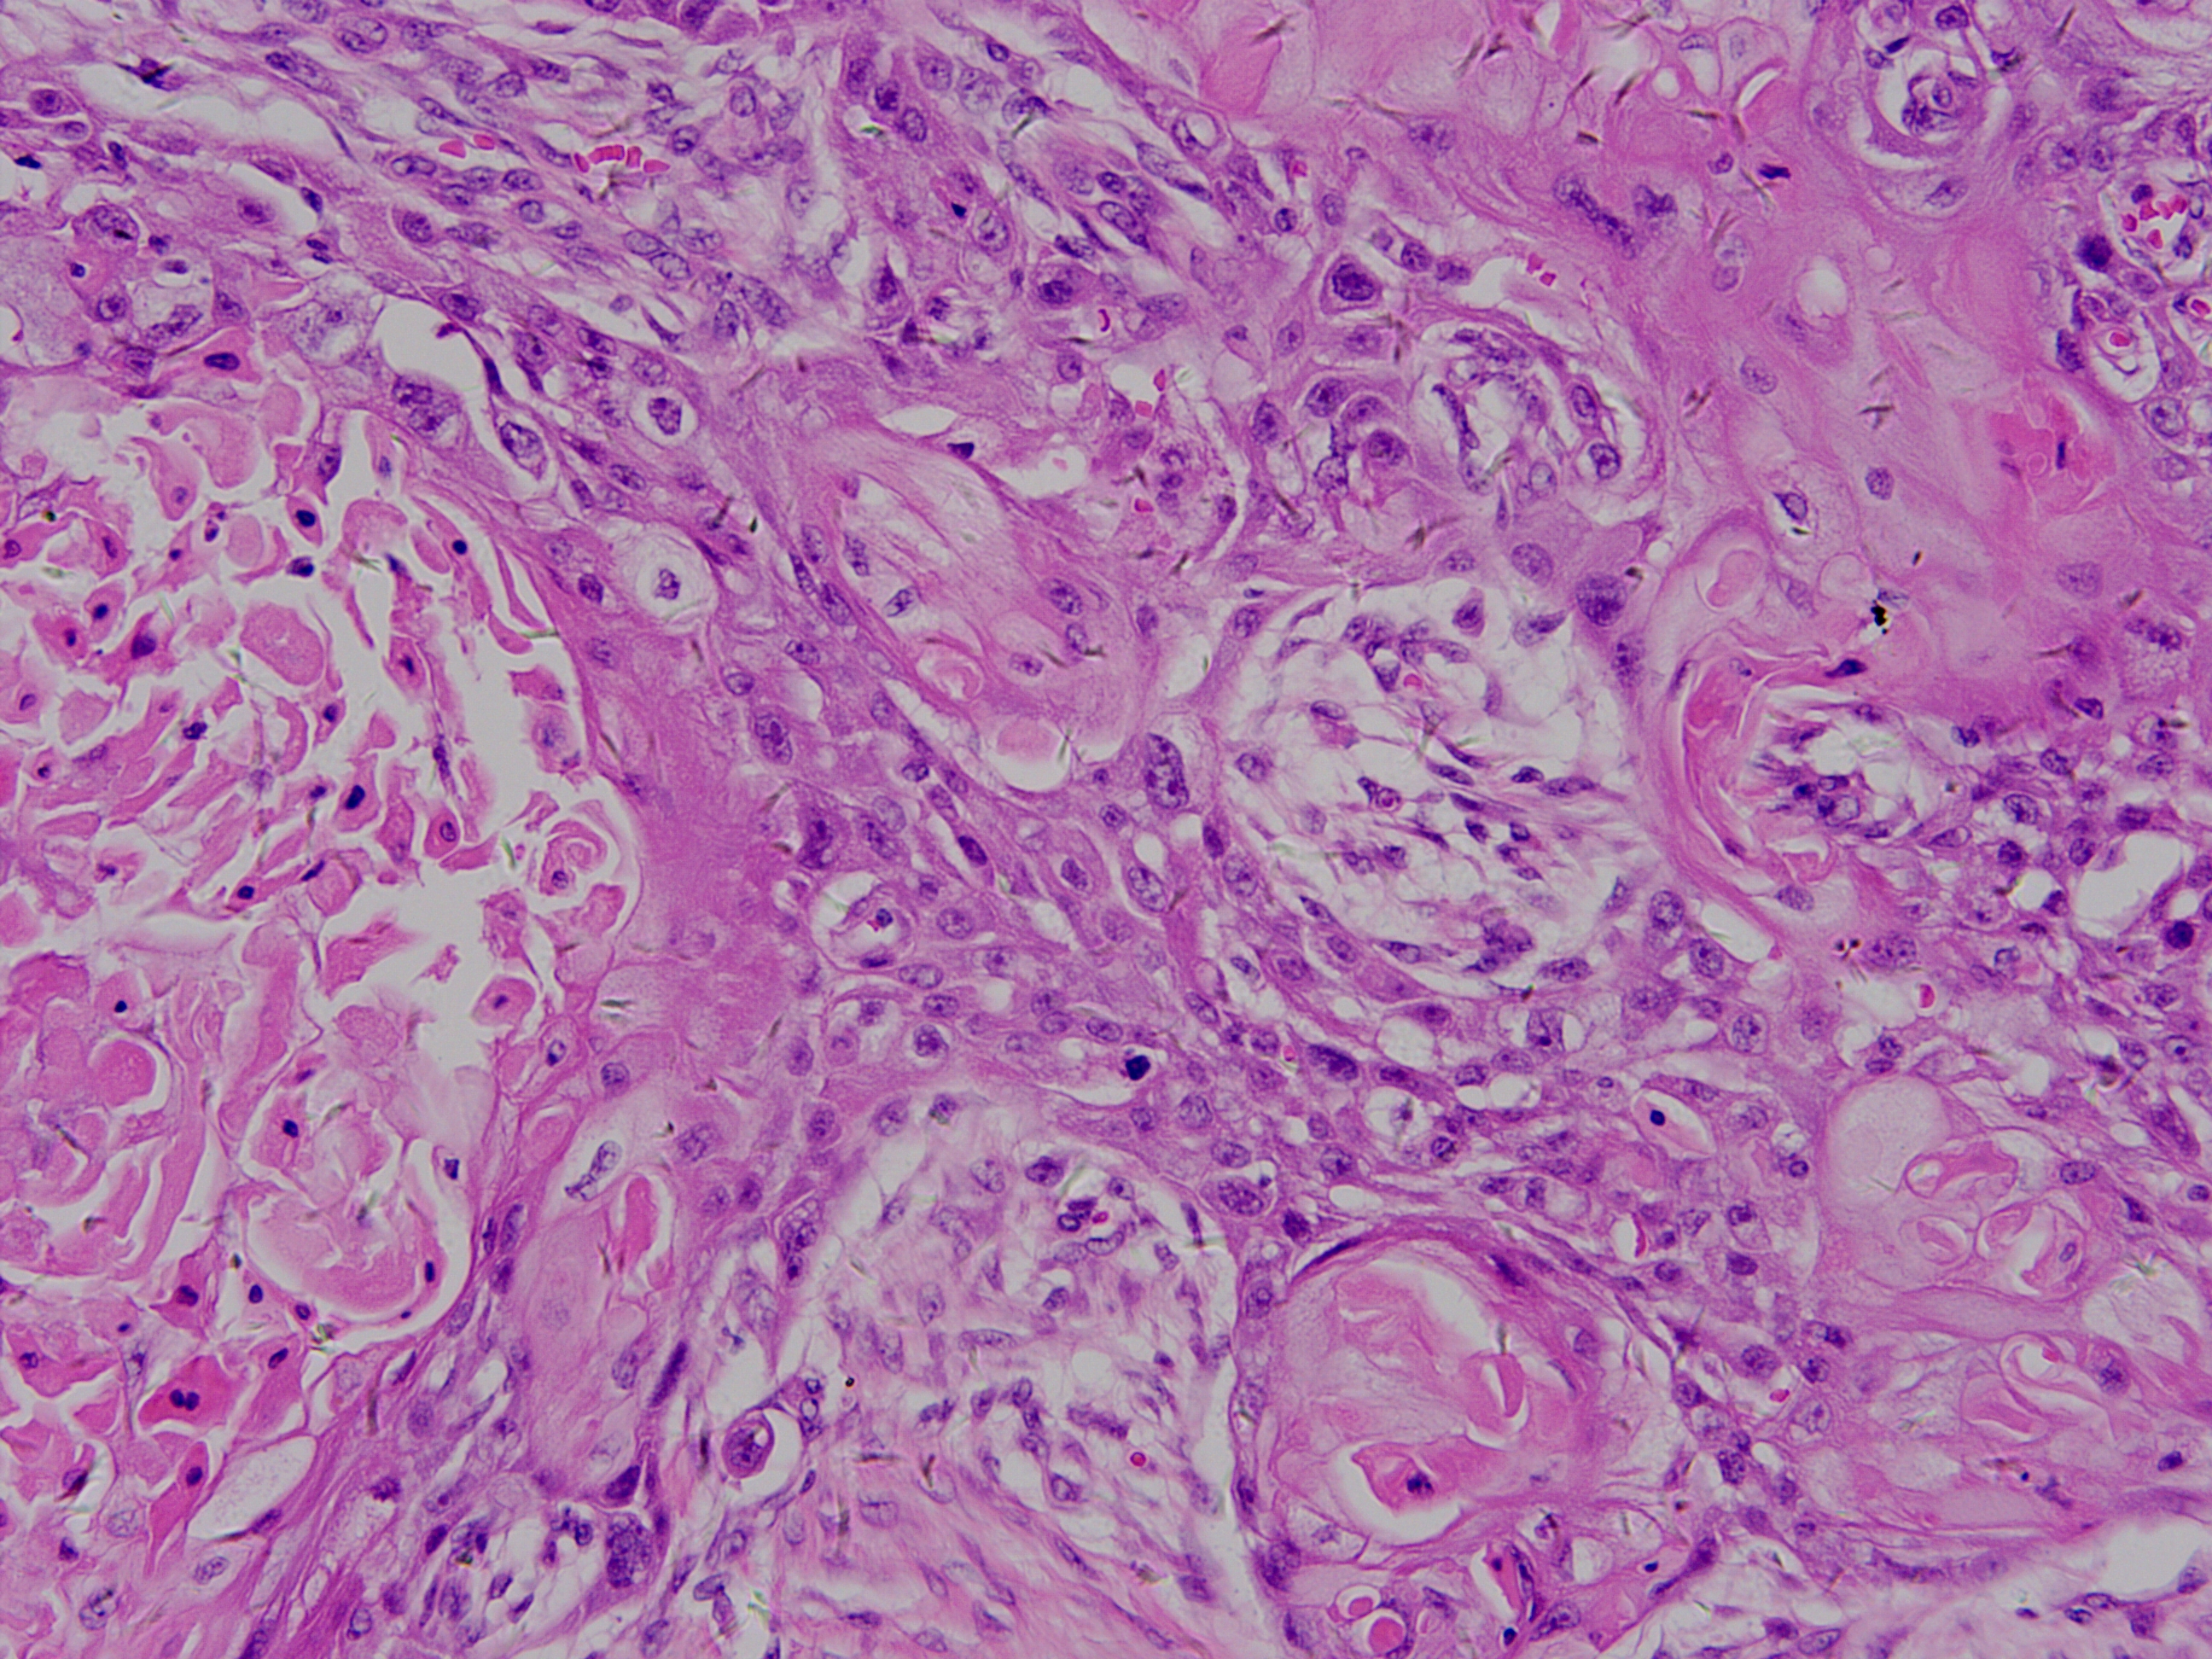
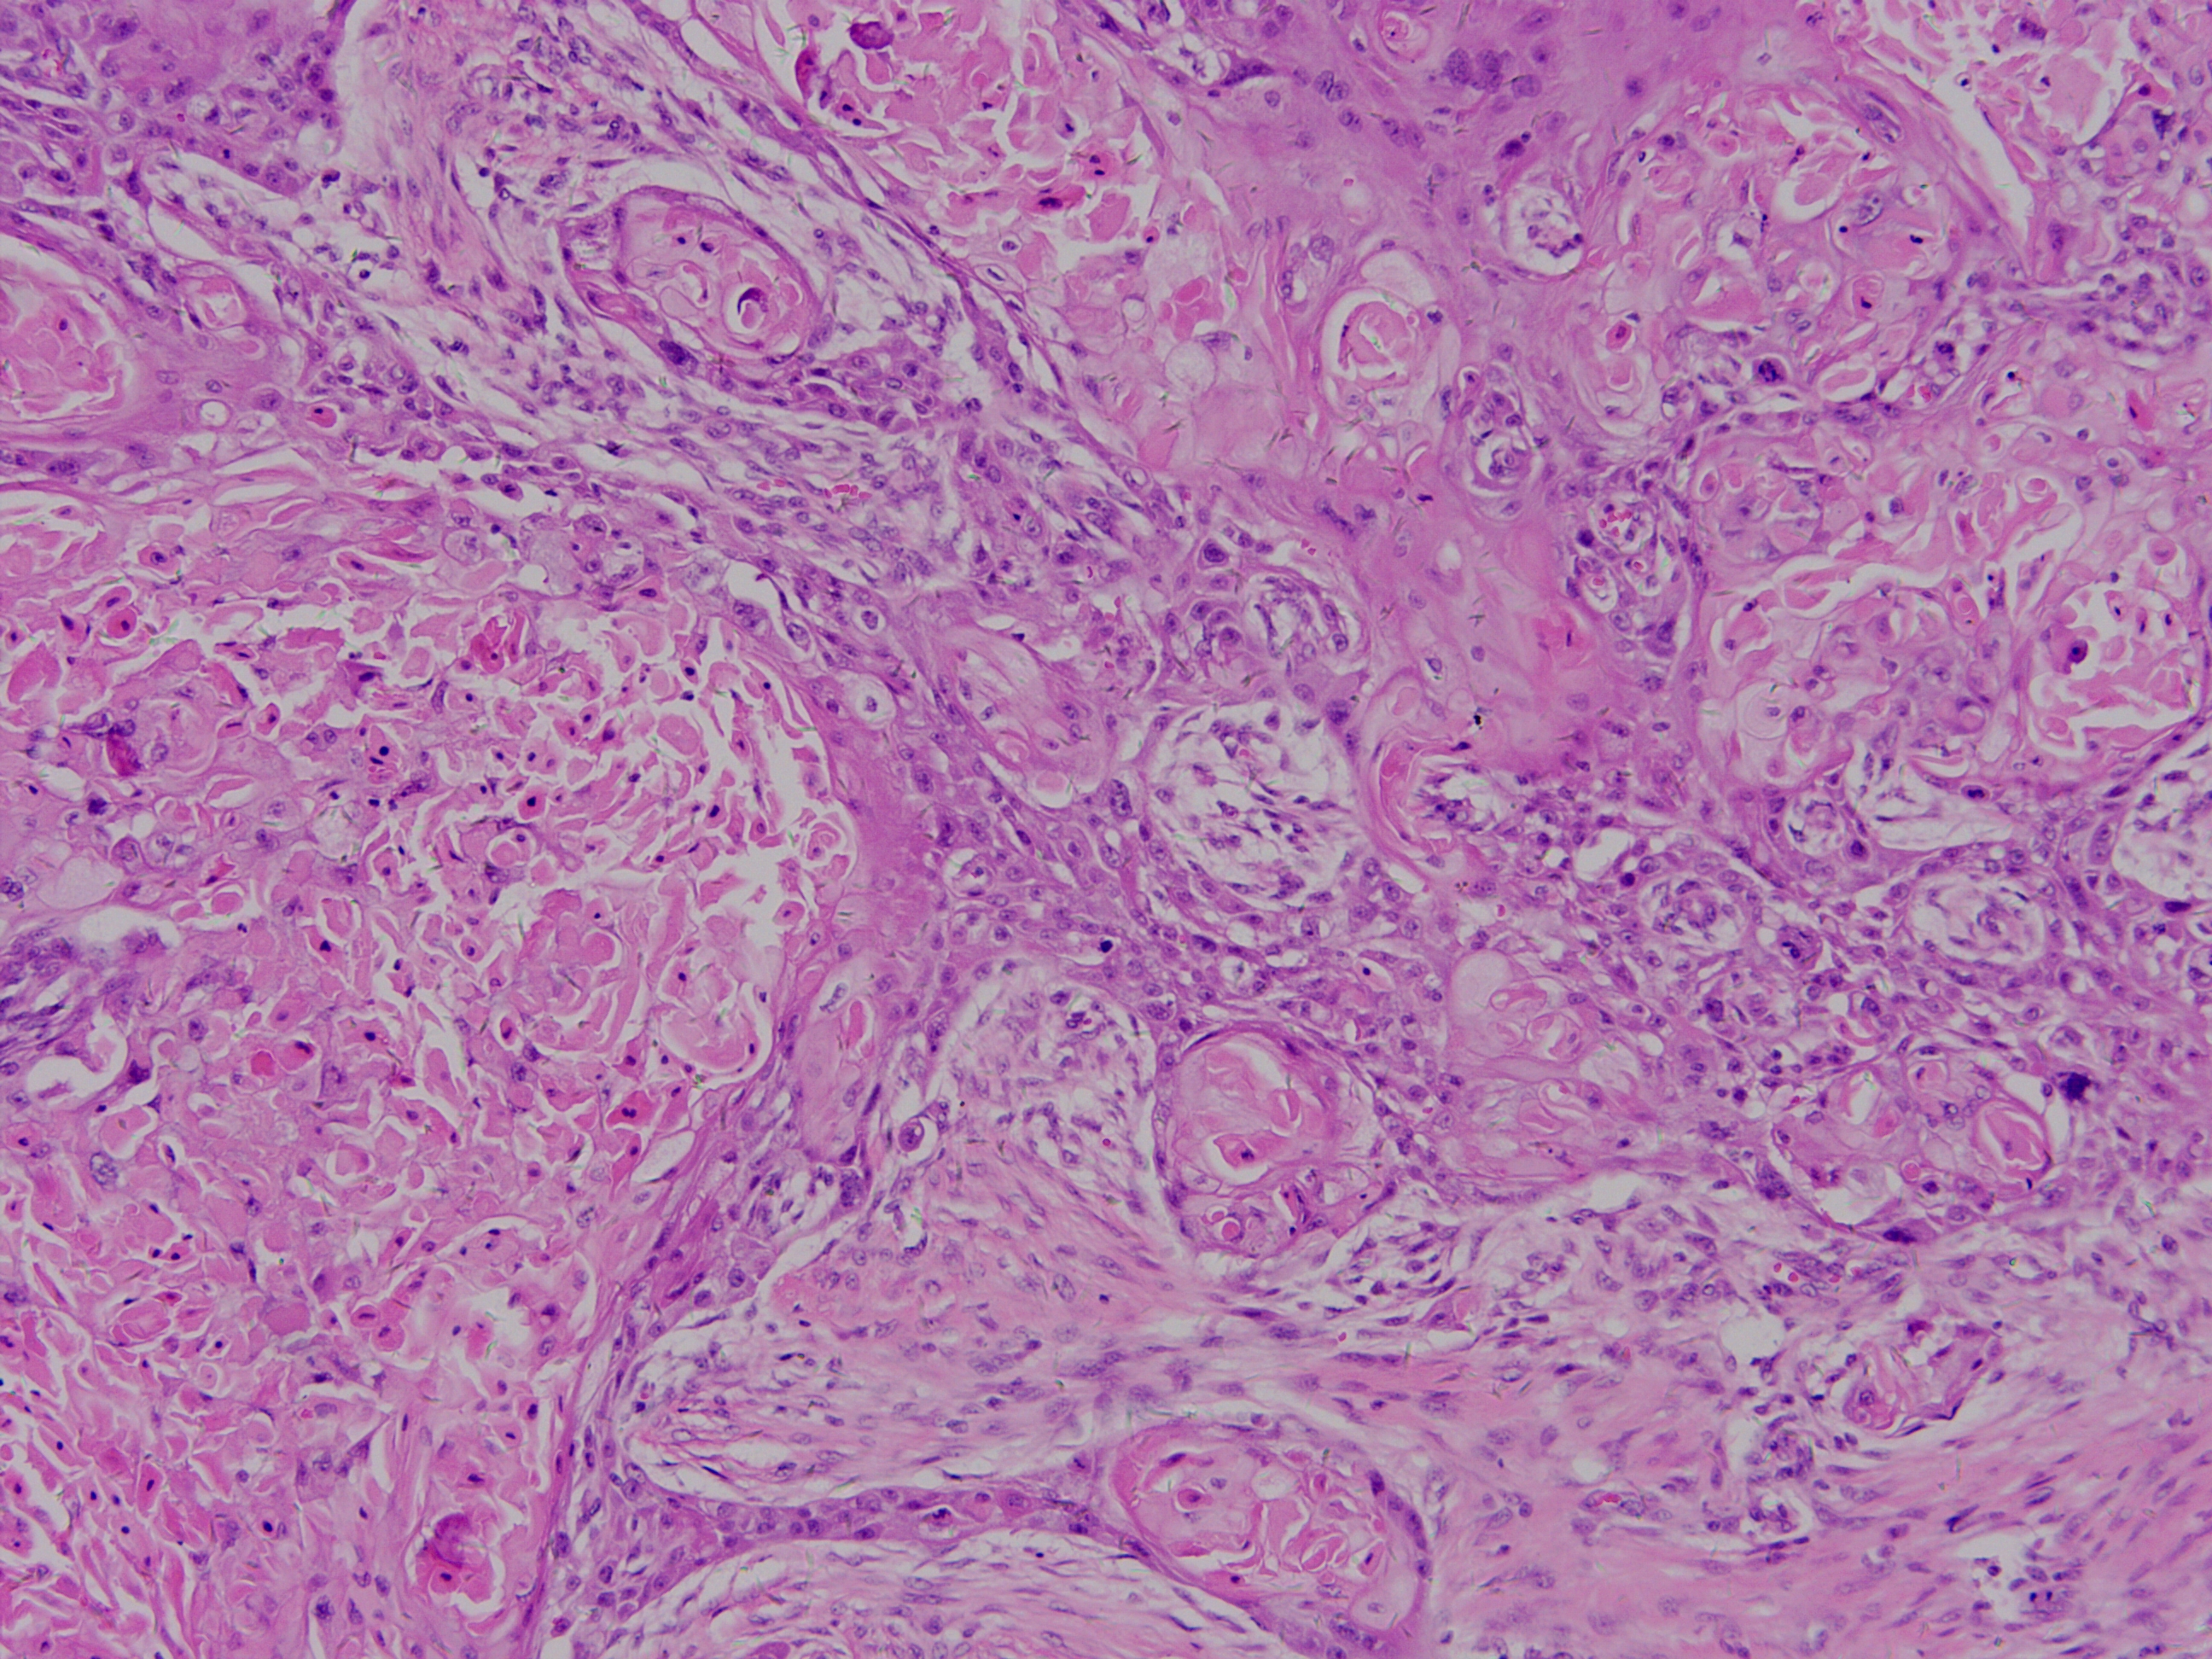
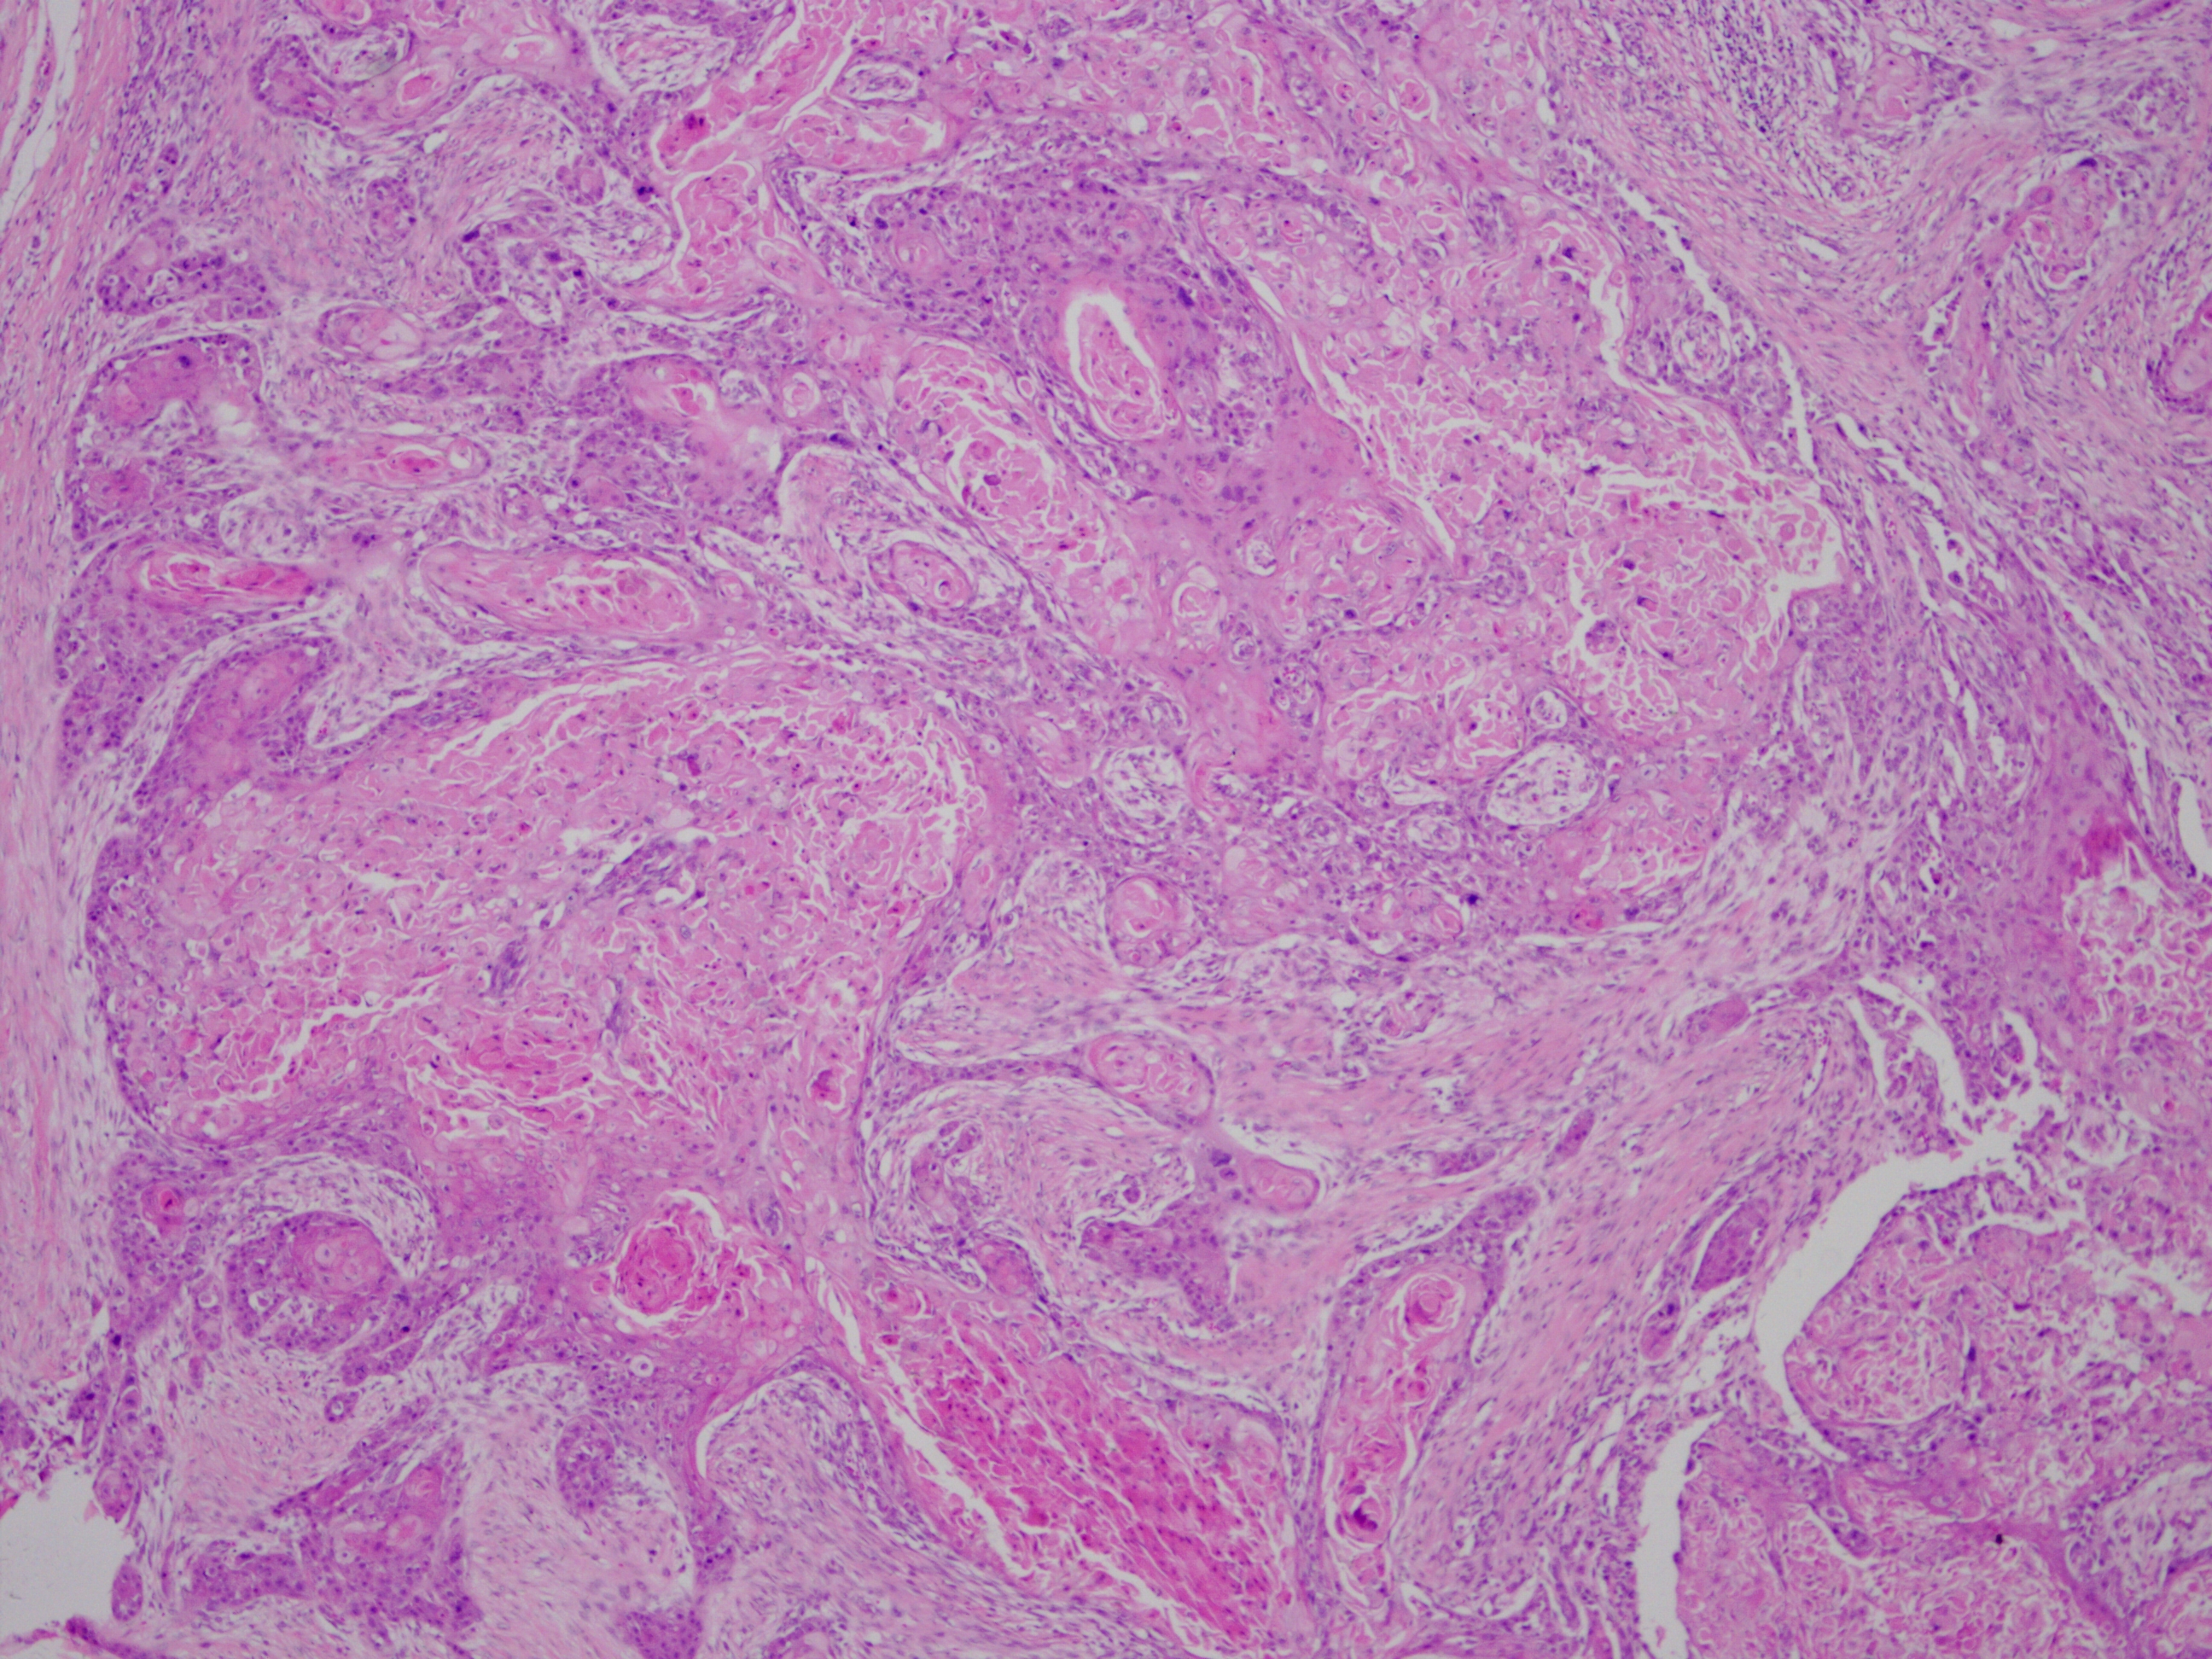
Light microscopy, hematoxylin and eosin stain, tissue from the mouth or throat. In view is the tumor core at original magnifications of x200, x100 and x40, in that order.
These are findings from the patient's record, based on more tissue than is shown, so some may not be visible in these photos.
The diagnosis is squamous cell carcinoma, well differentiated. Recorded findings include vascular invasion. The record does not list perineural invasion. The surgical margin was recorded as clear of tumor.